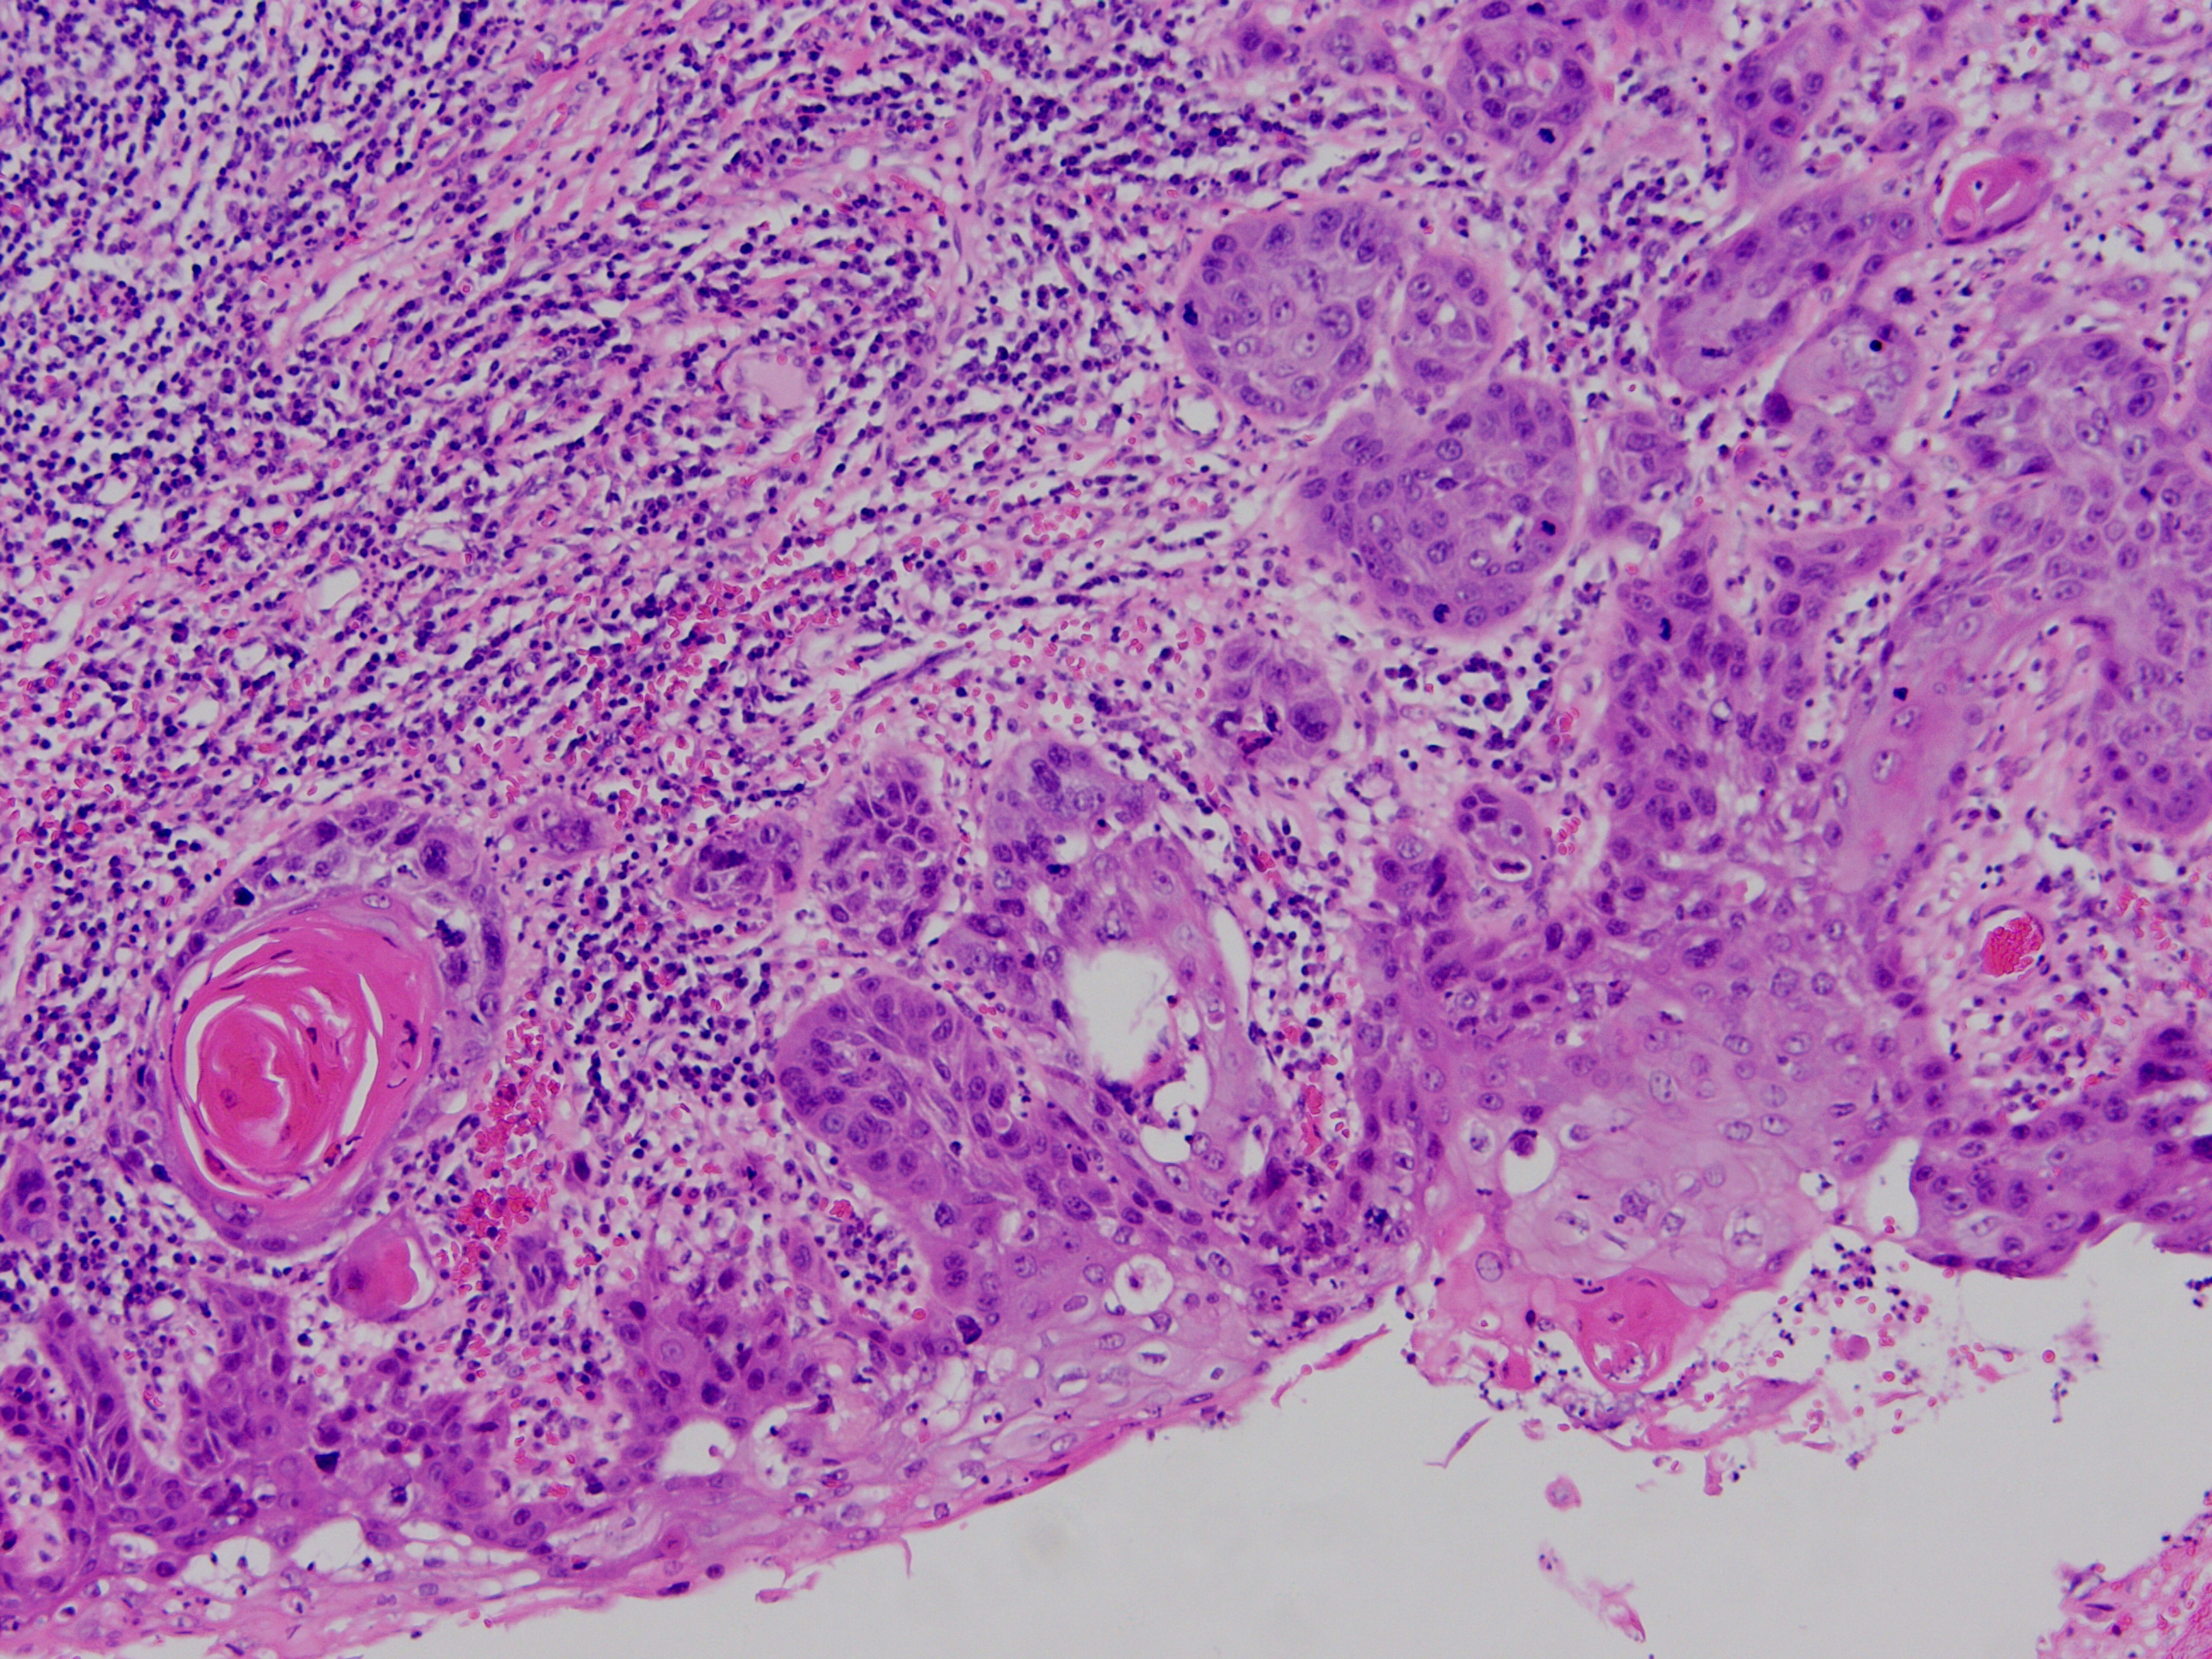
View 1: ×100.
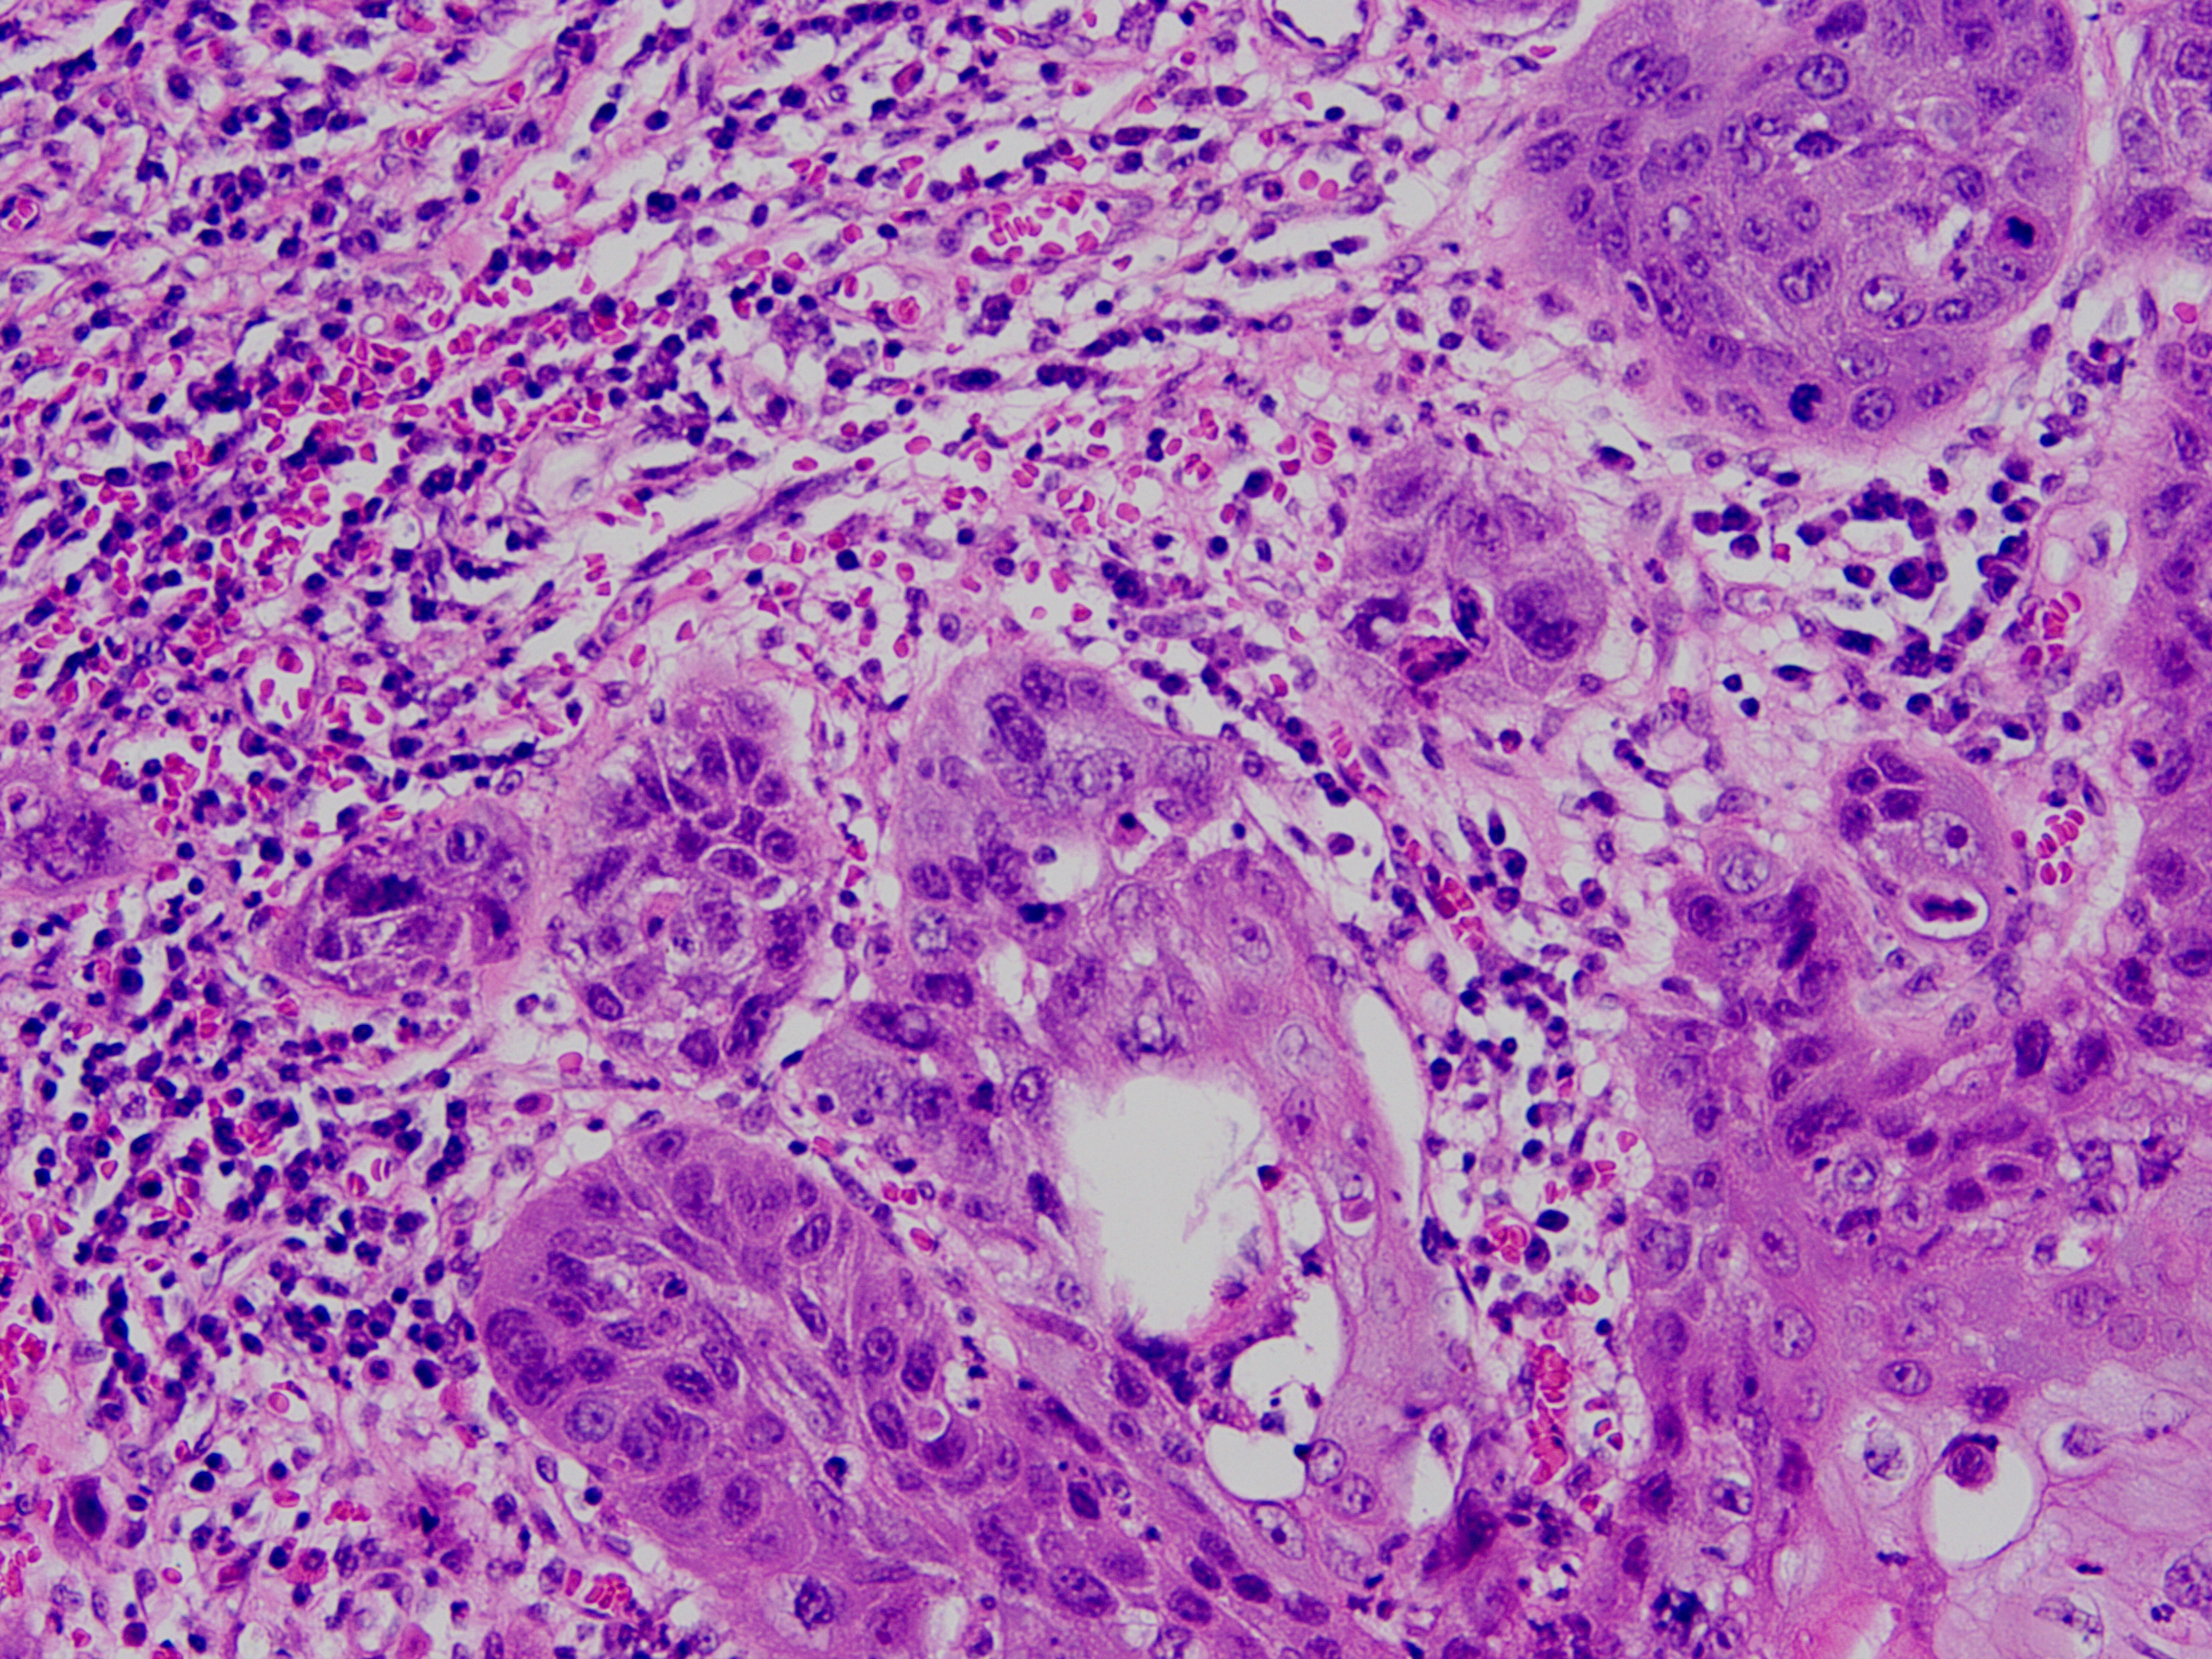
View 2: ×200.
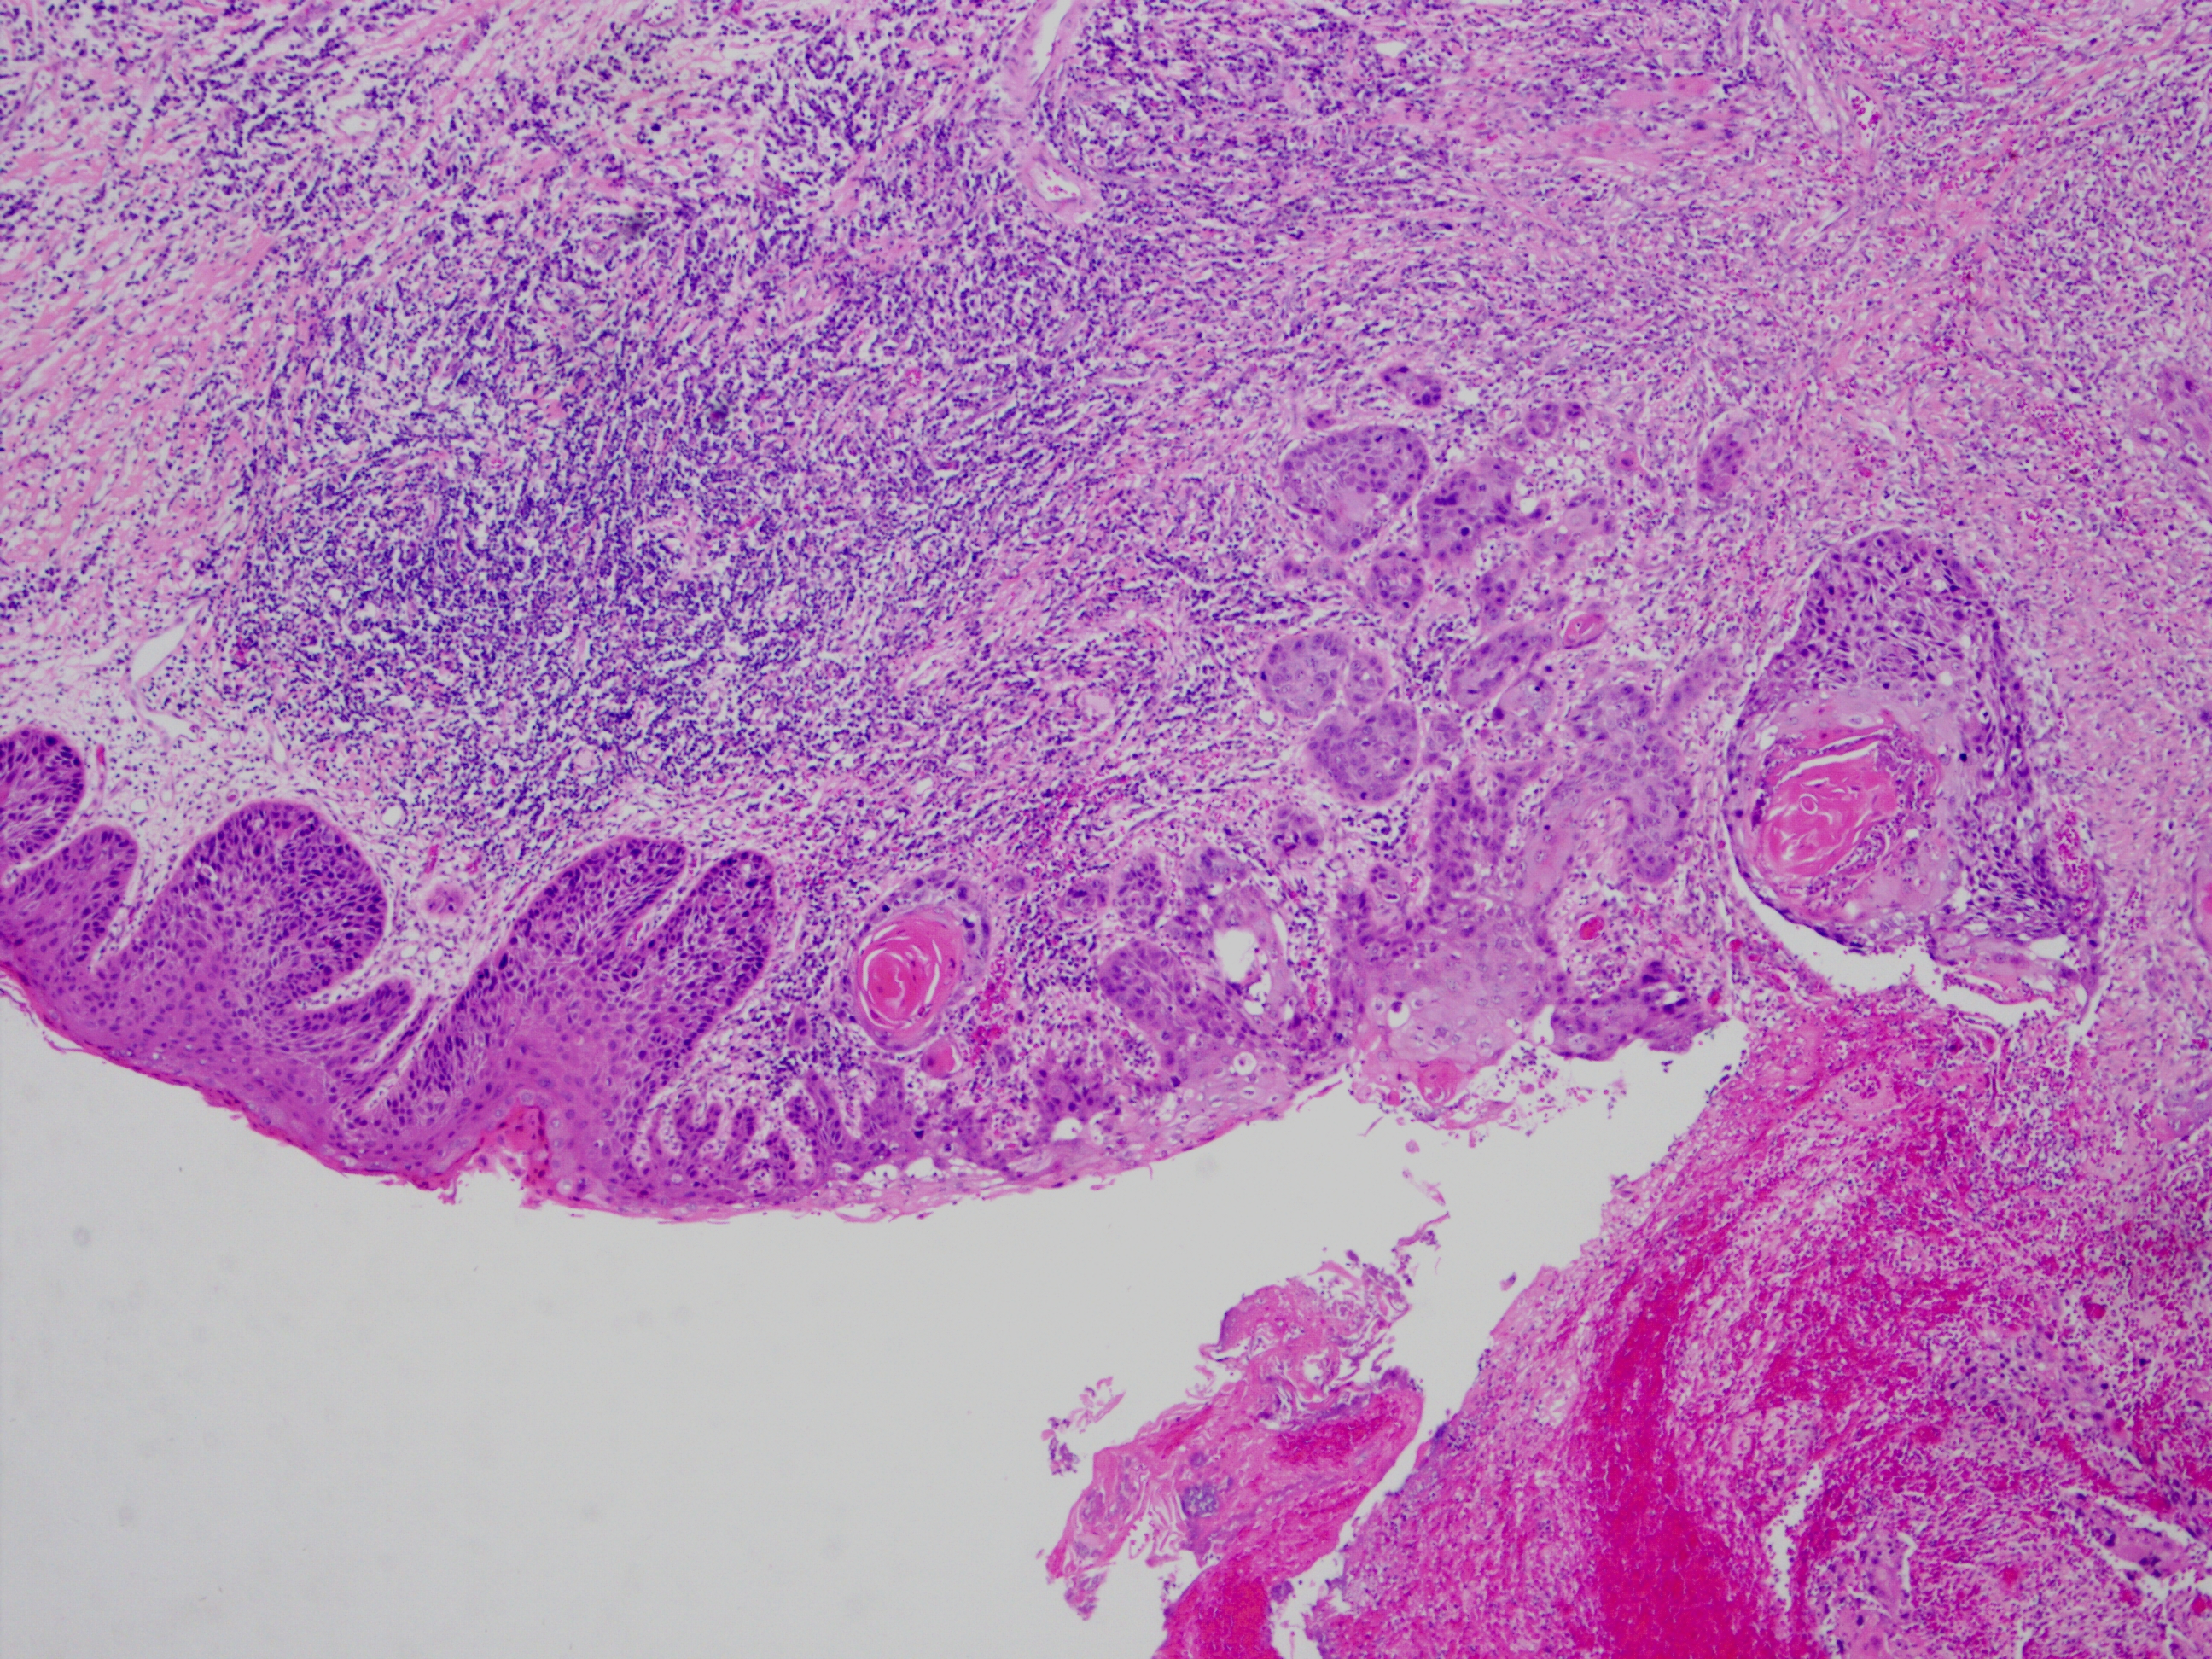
View 3: ×40.
H&E section from the gingiva or jaw showing the lesion.
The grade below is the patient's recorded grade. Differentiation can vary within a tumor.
The tumor was diagnosed as oral squamous cell carcinoma, moderately differentiated.